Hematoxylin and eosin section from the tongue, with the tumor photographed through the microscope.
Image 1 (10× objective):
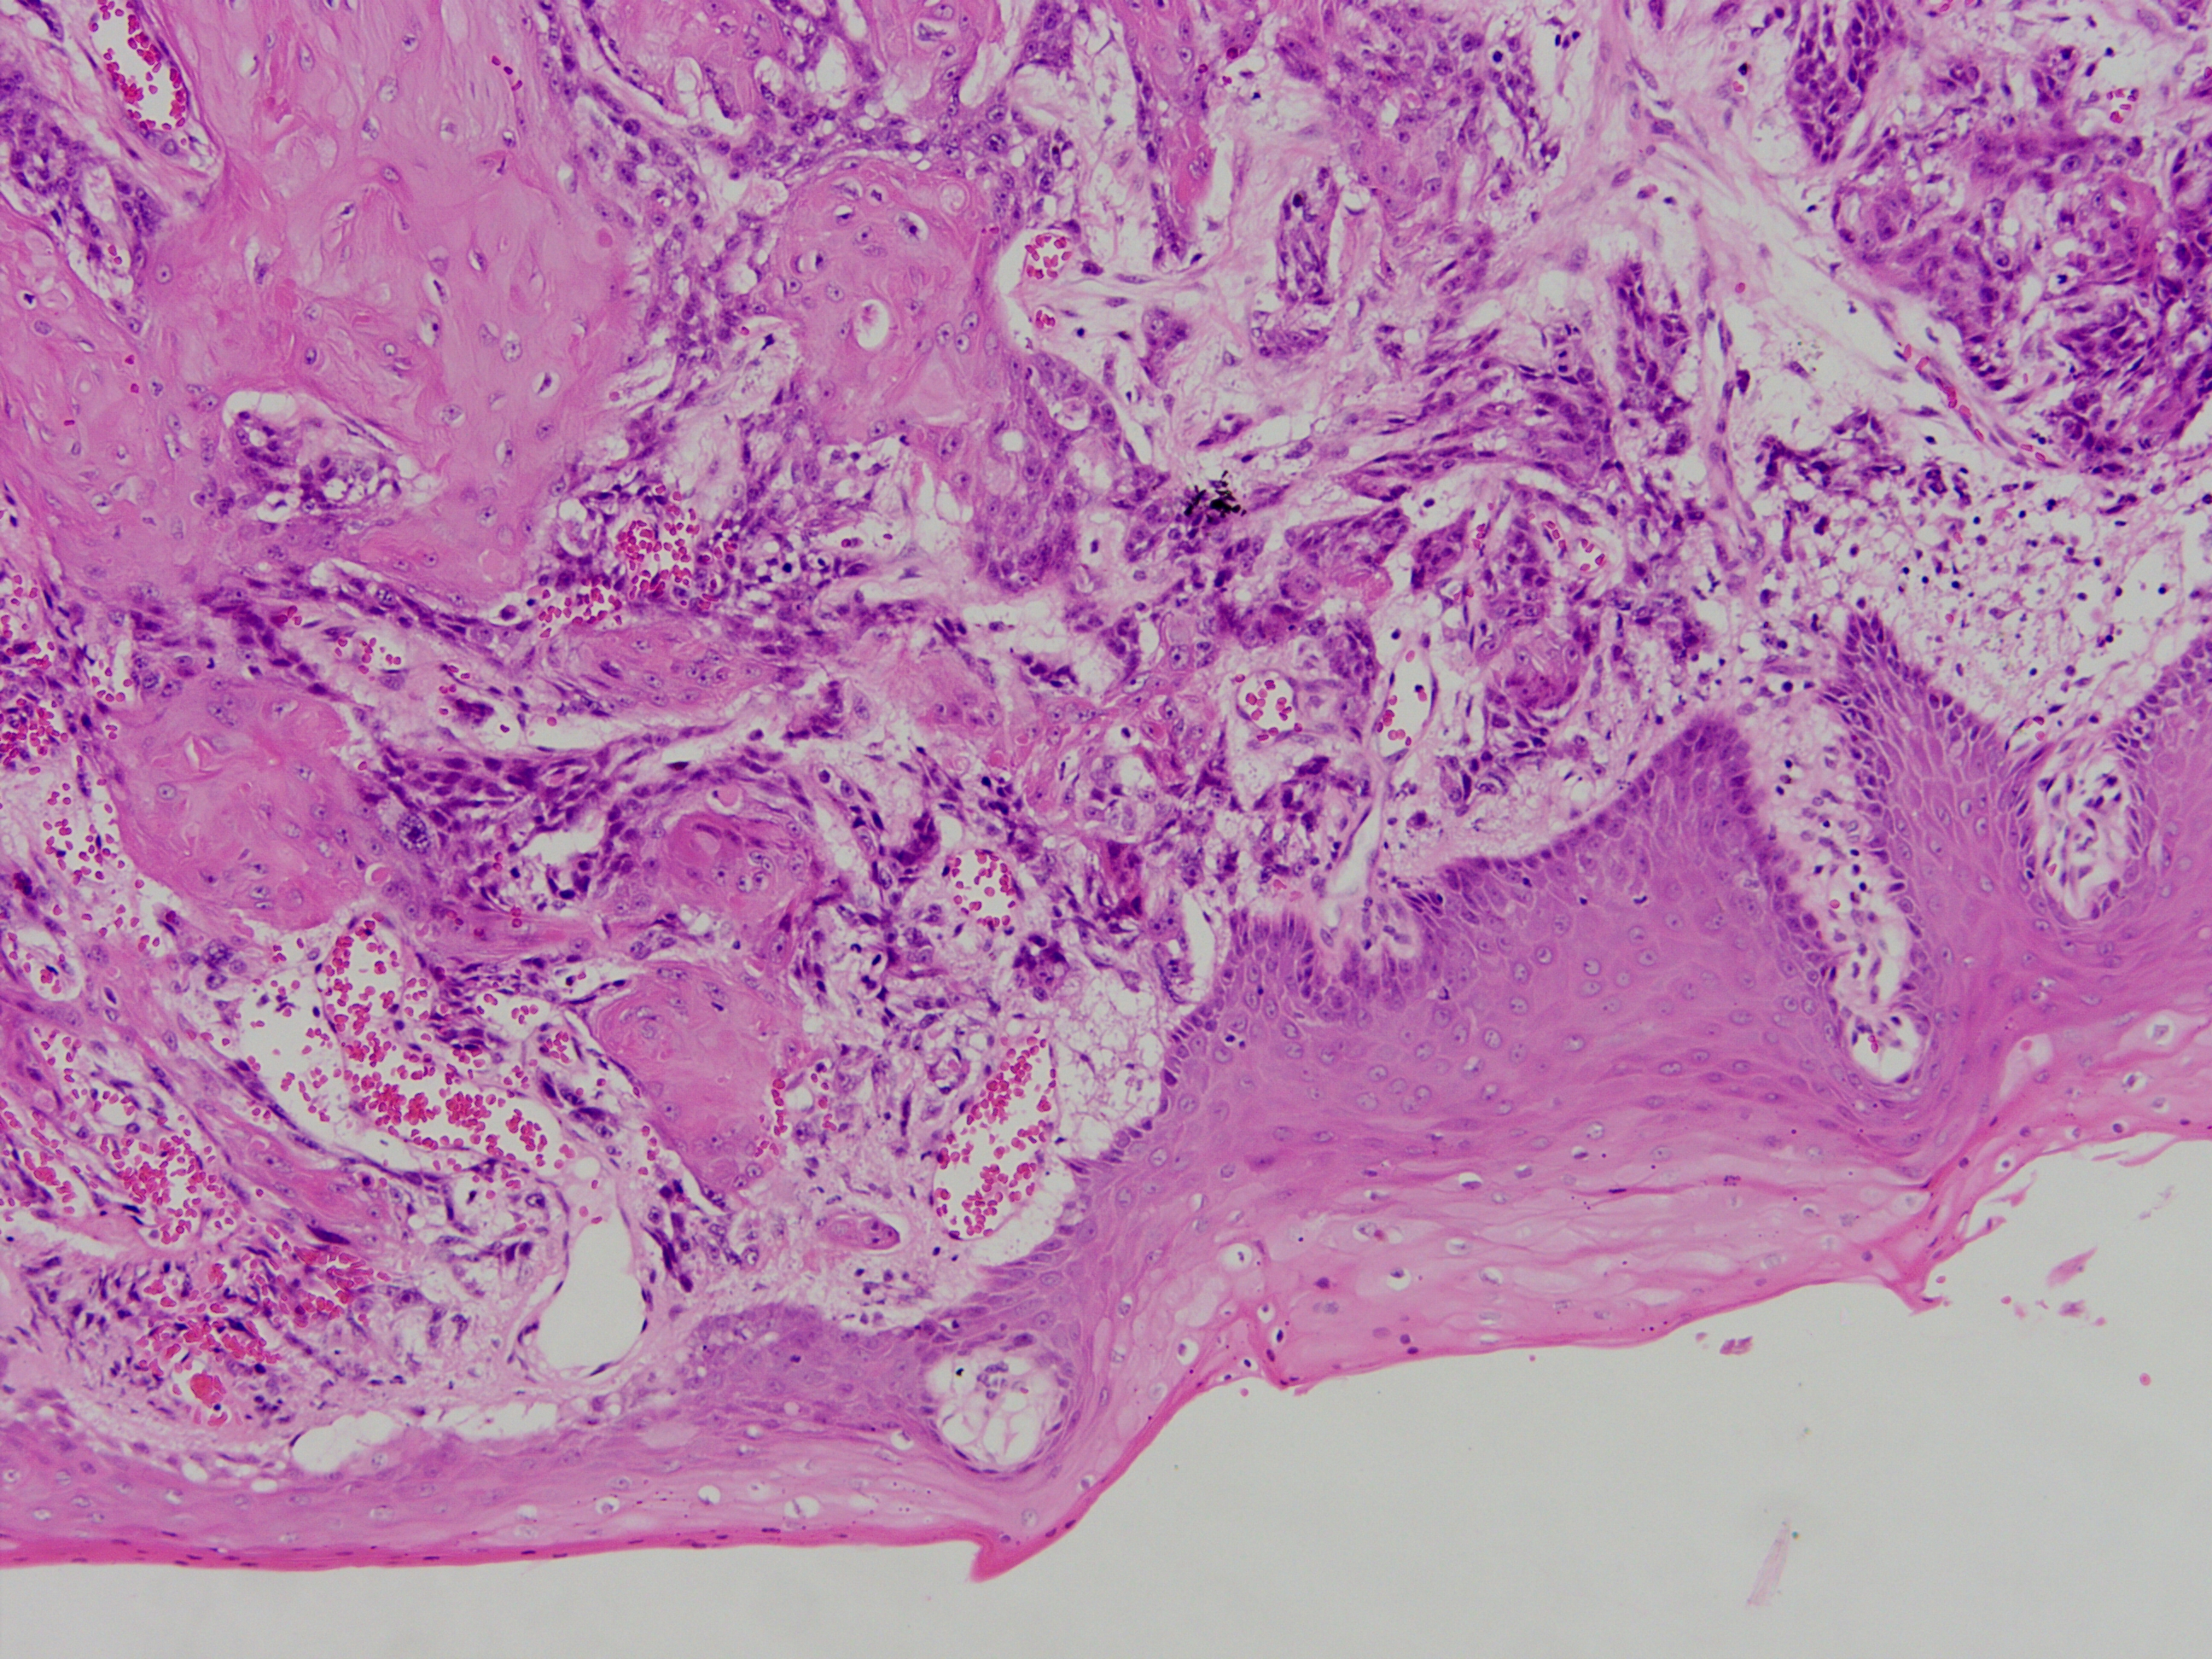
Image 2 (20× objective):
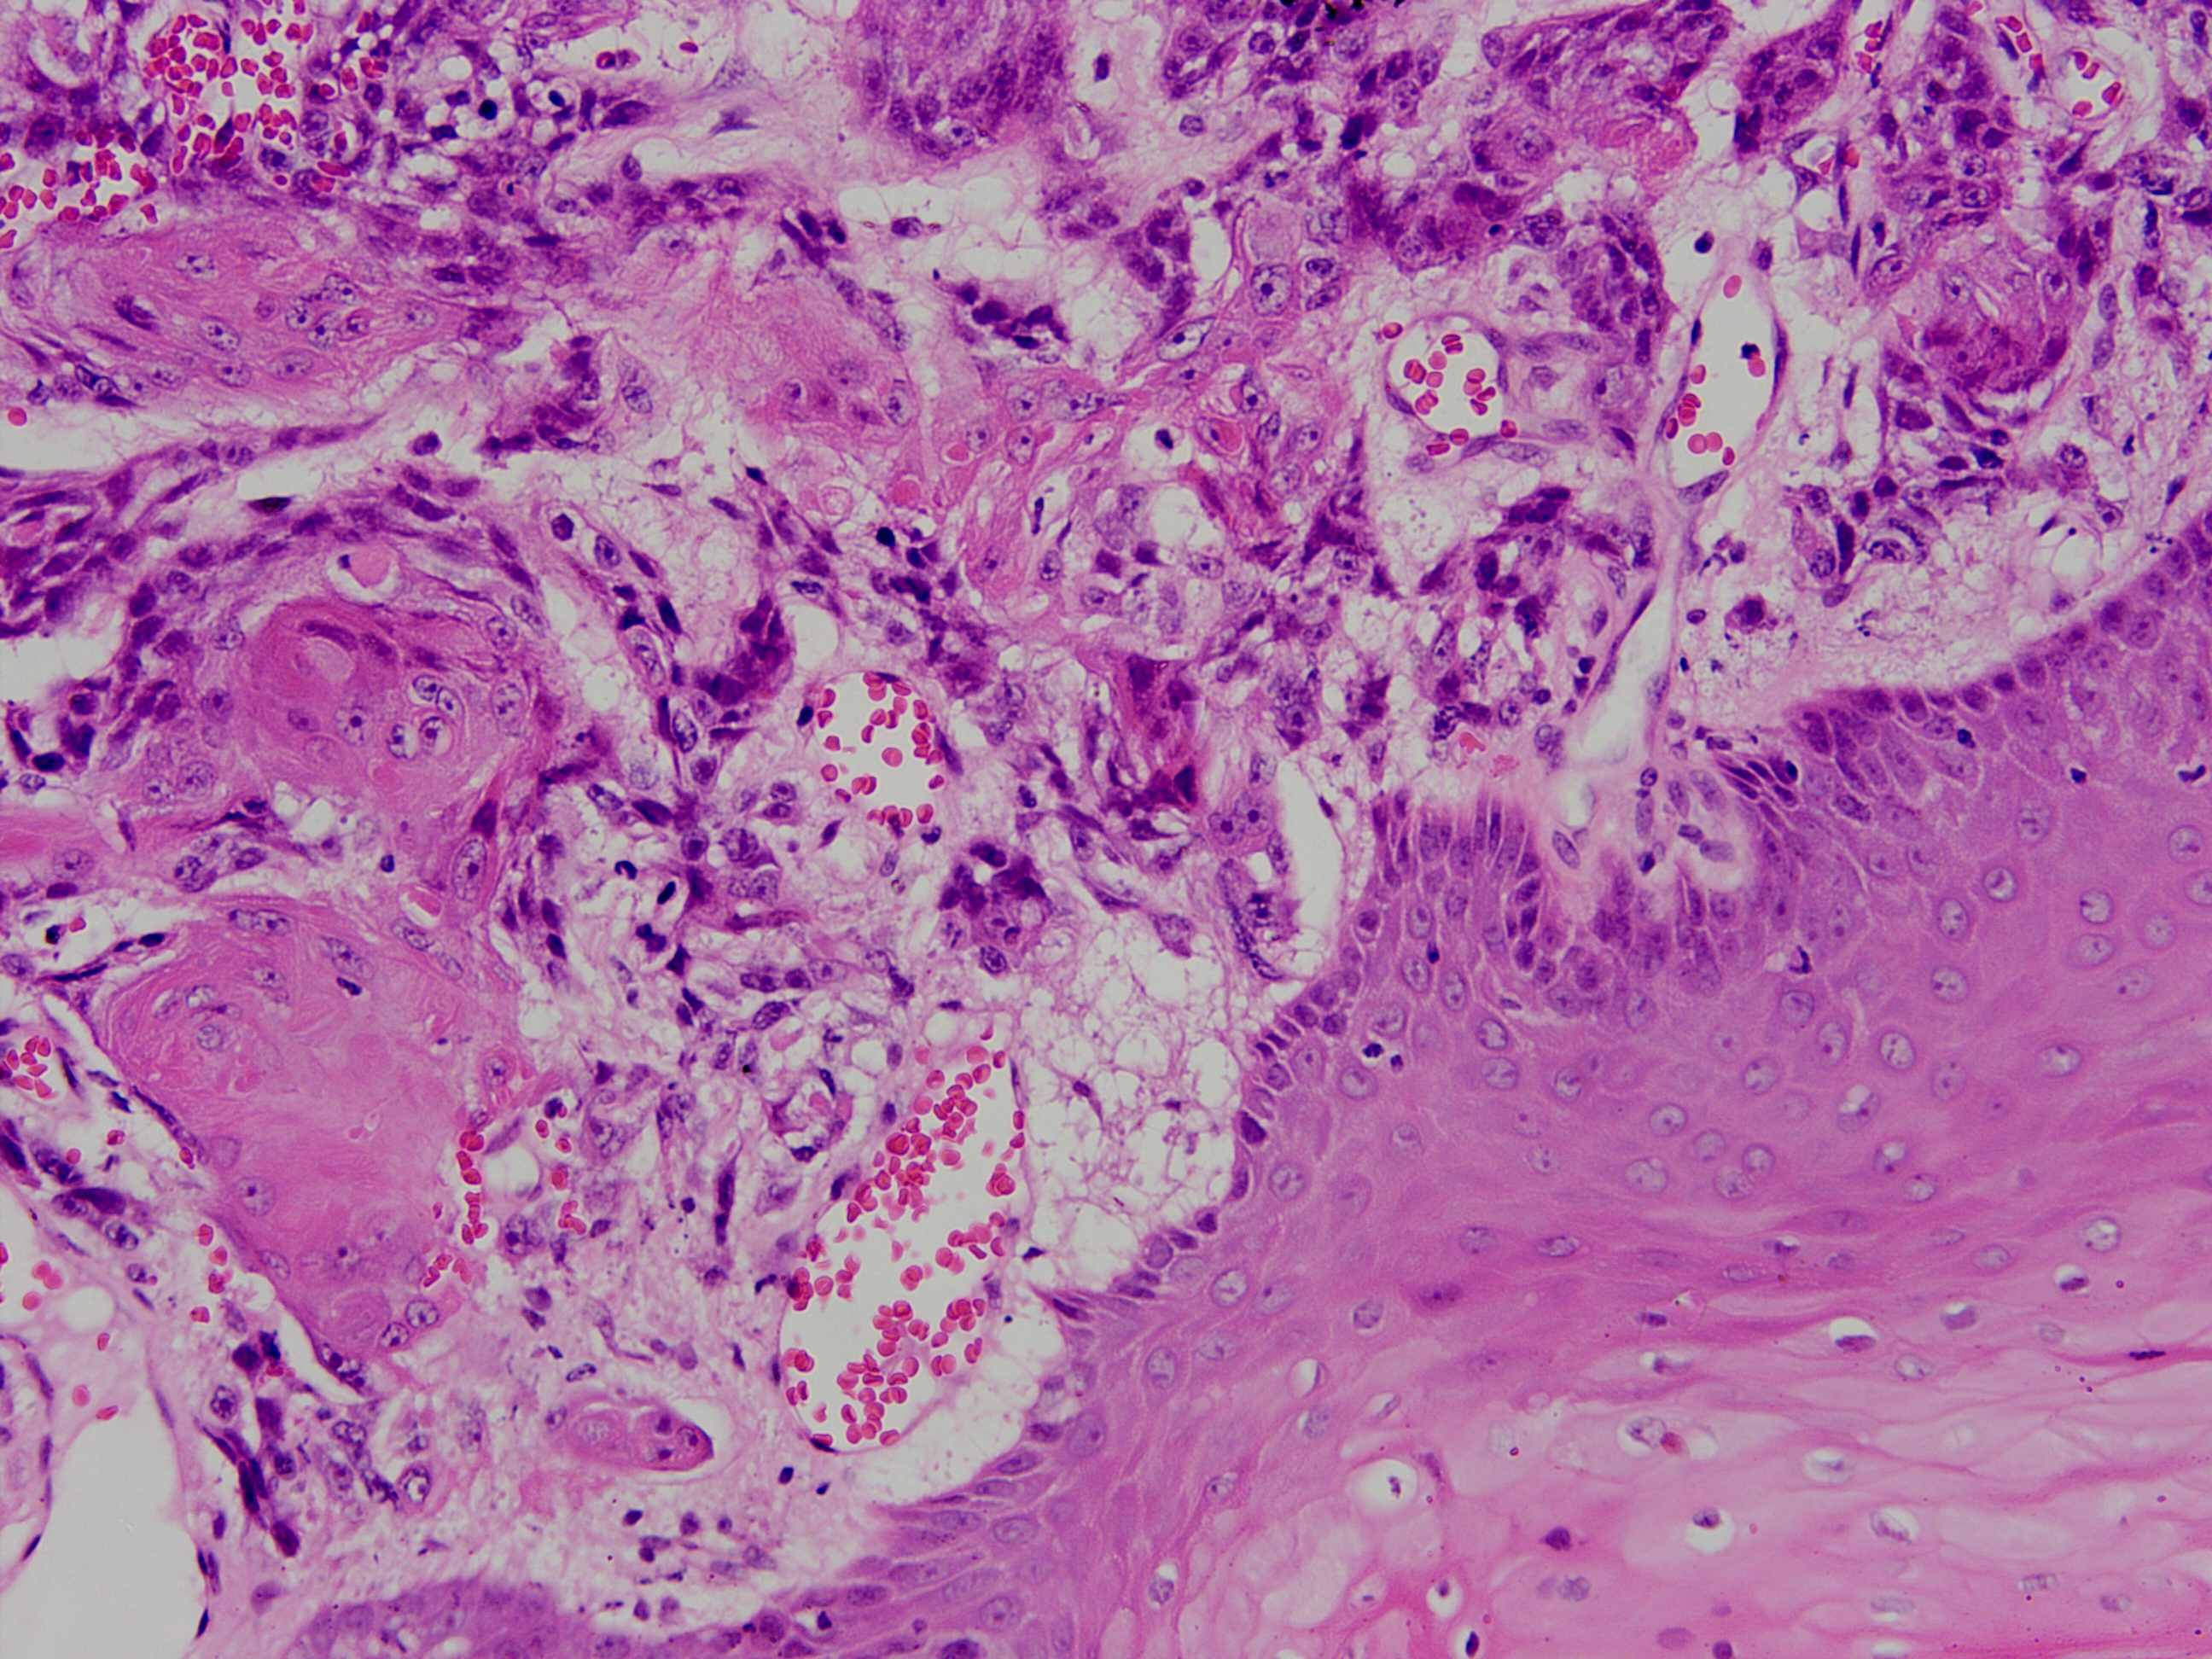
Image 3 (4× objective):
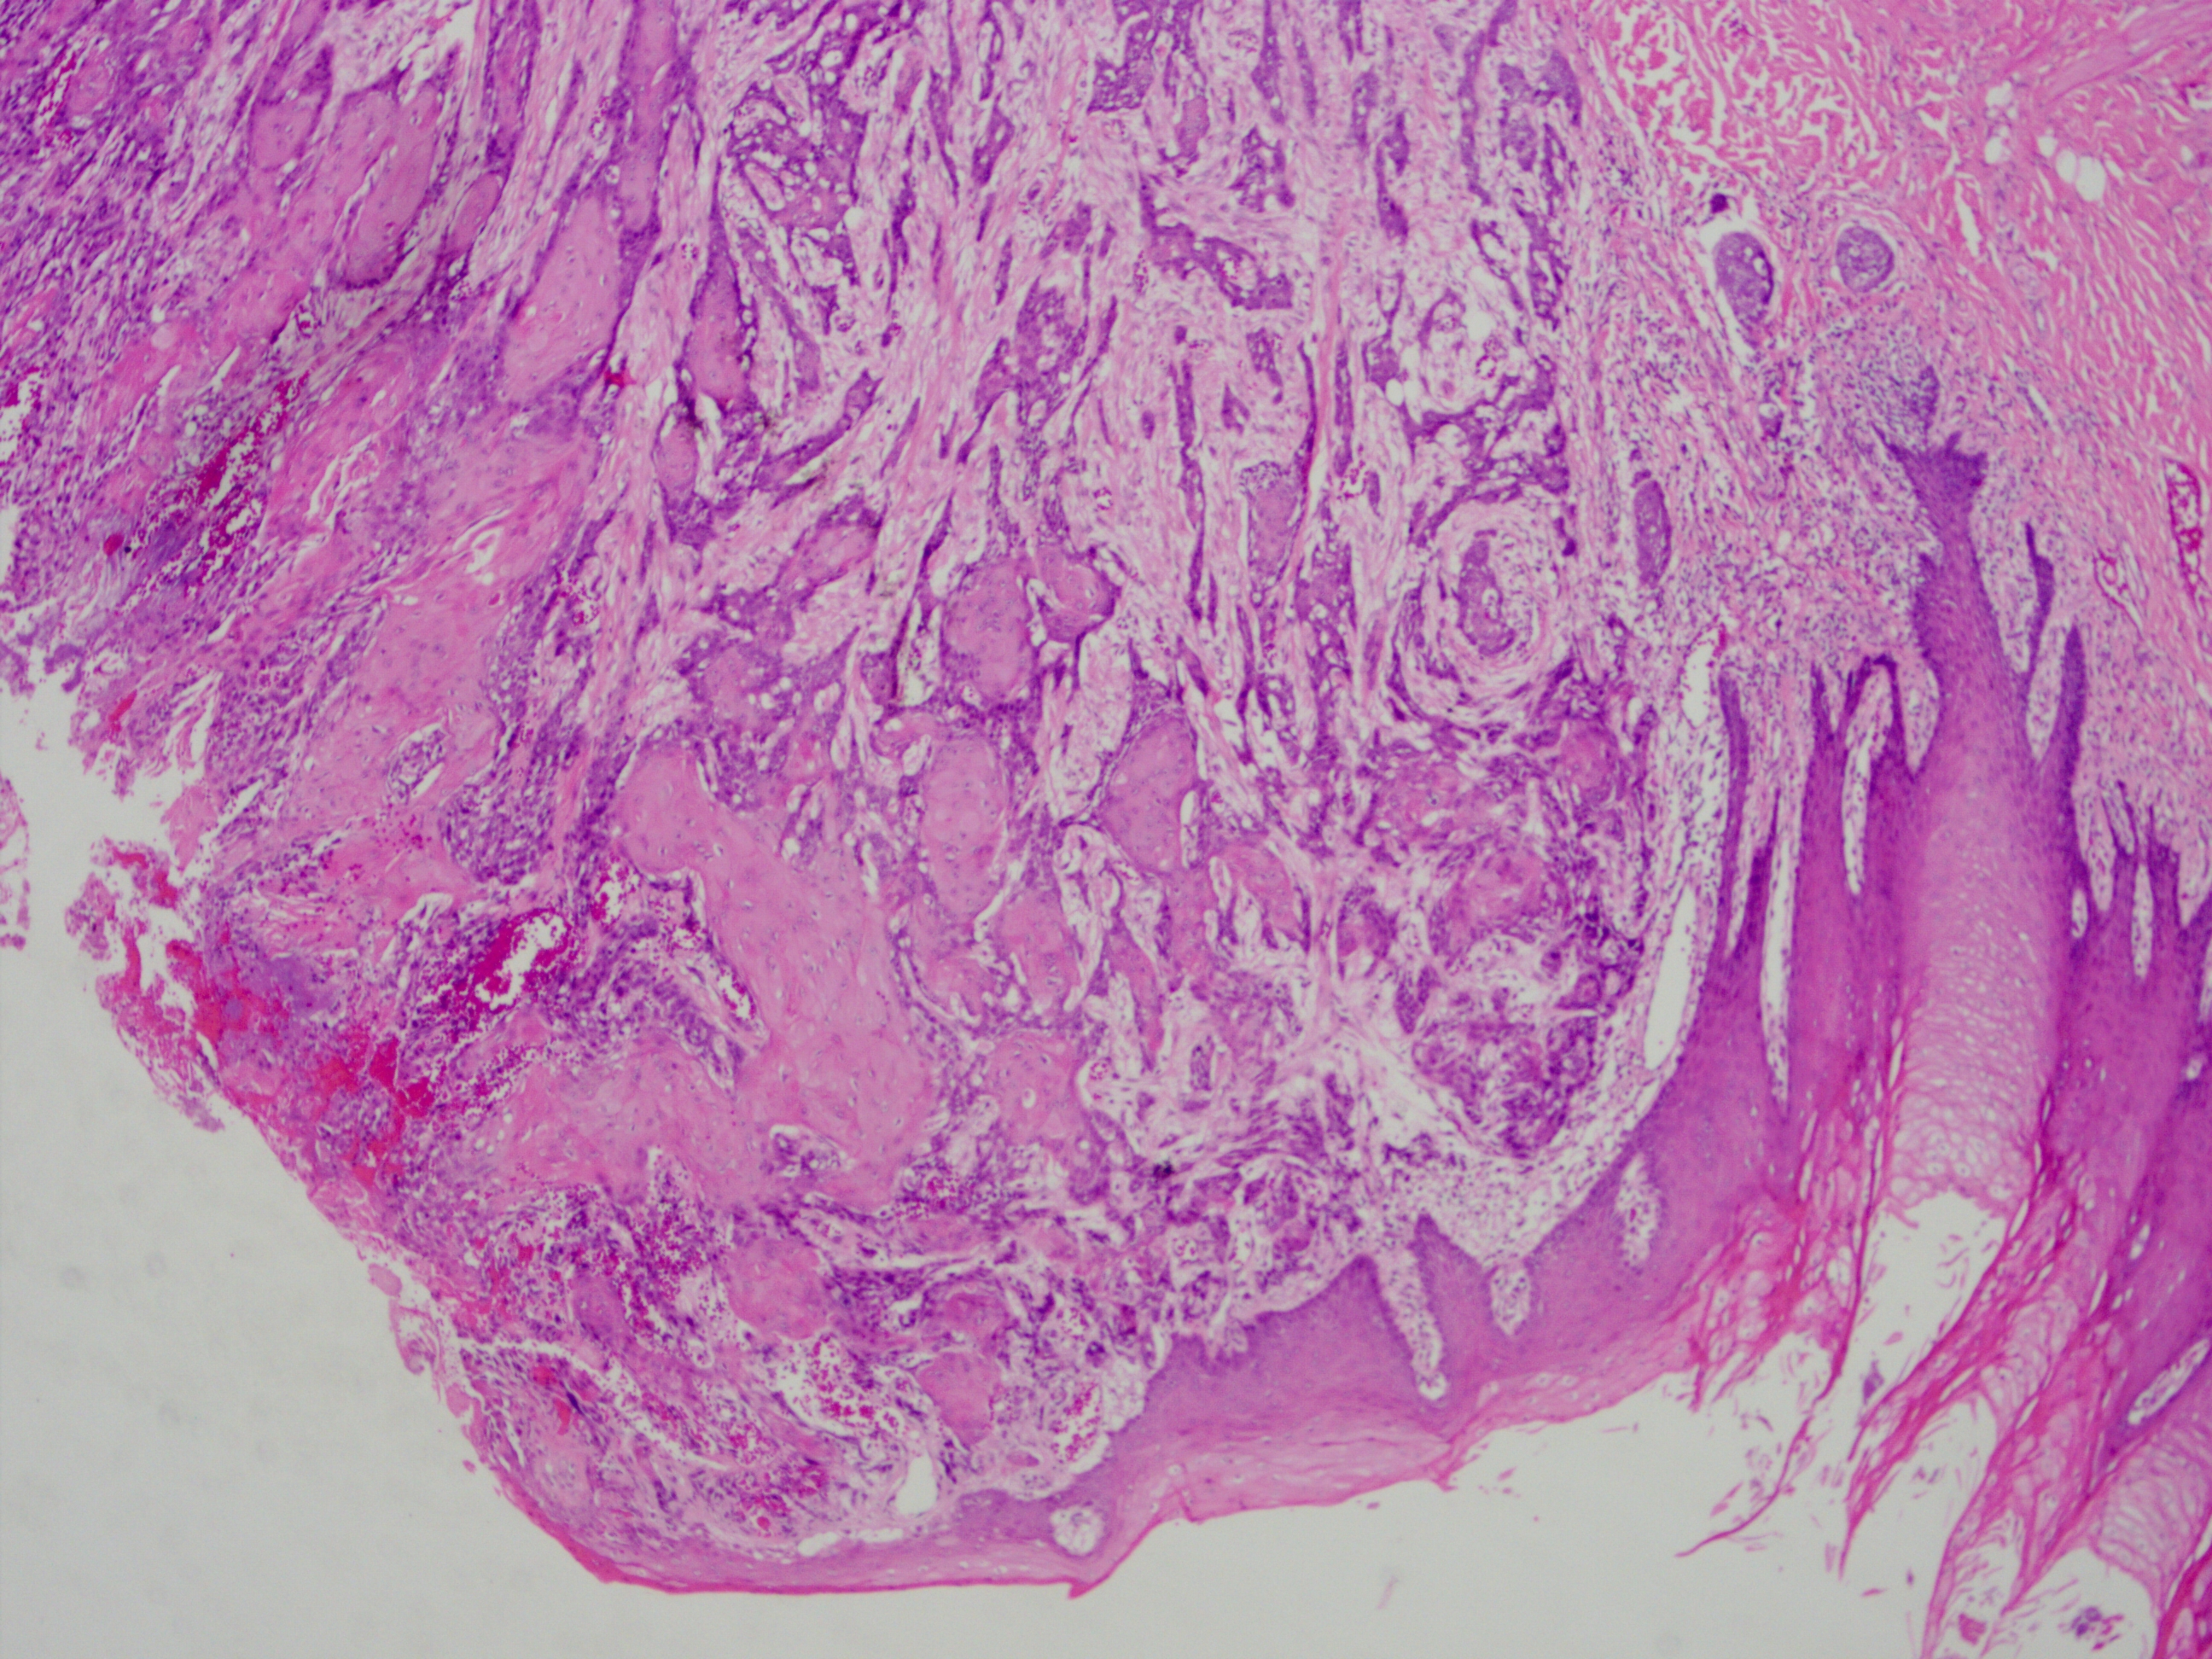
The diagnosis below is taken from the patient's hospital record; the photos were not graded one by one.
Diagnosis: oral squamous cell carcinoma
Differentiation: well differentiated